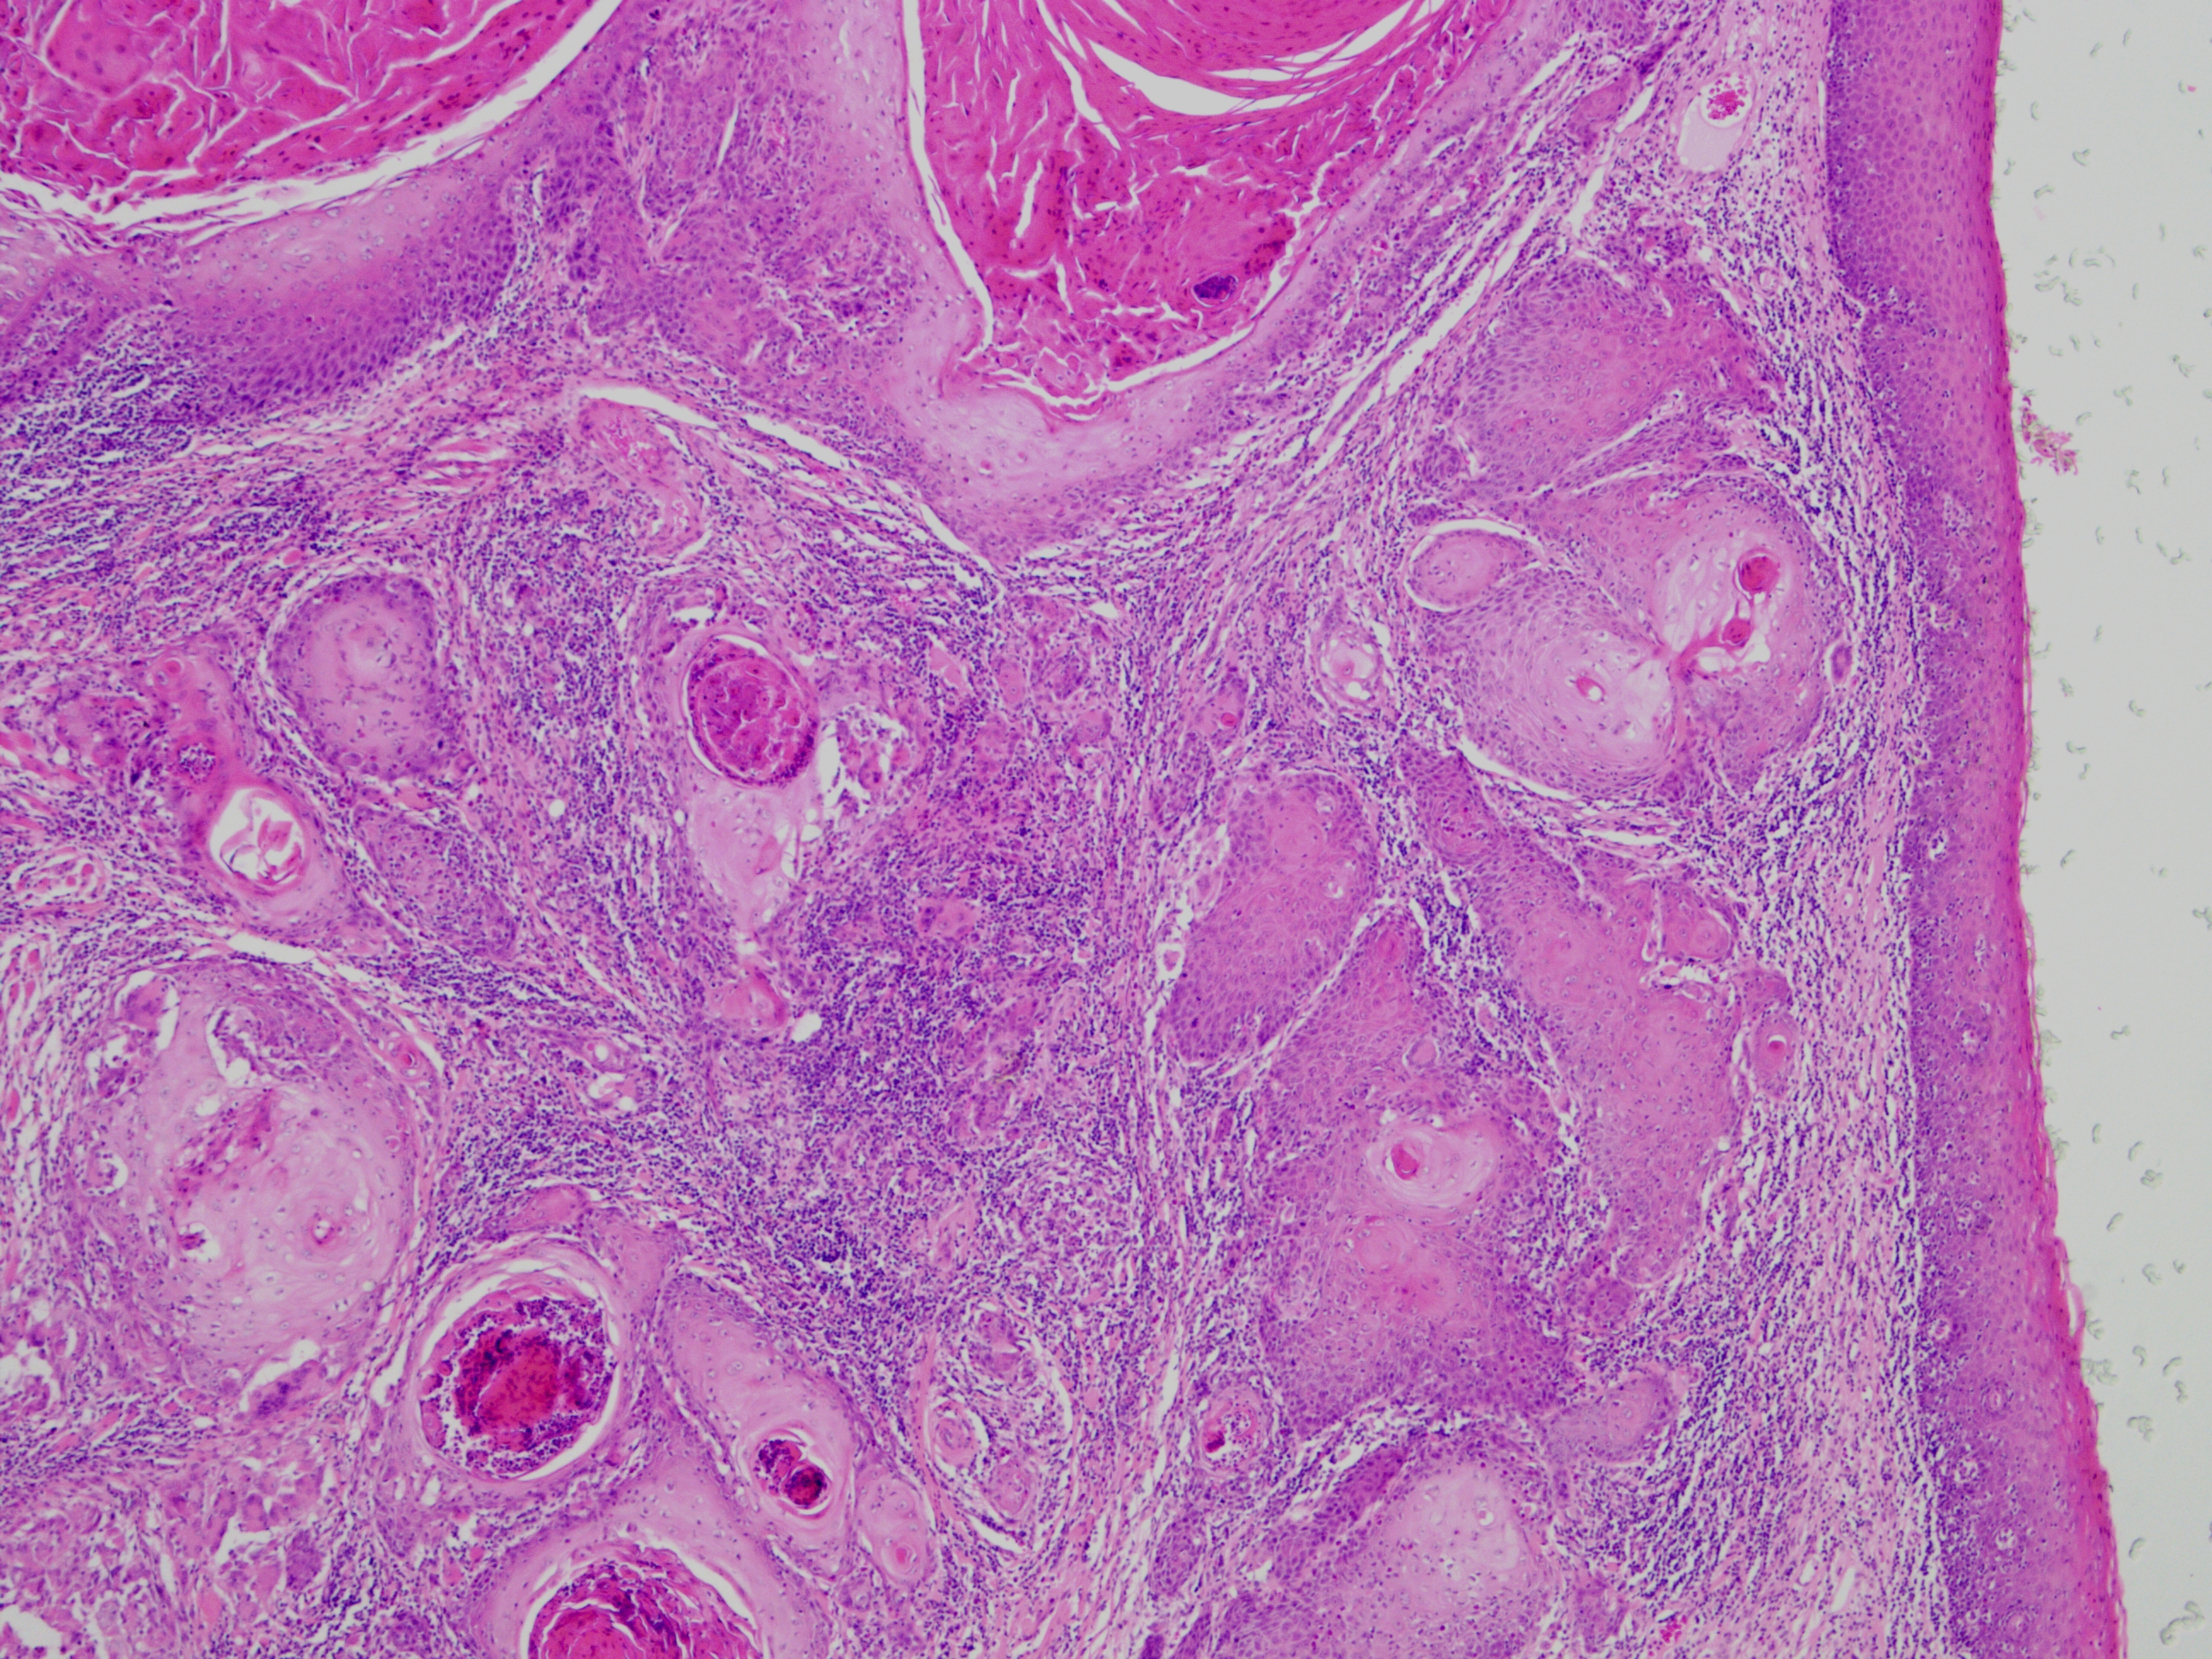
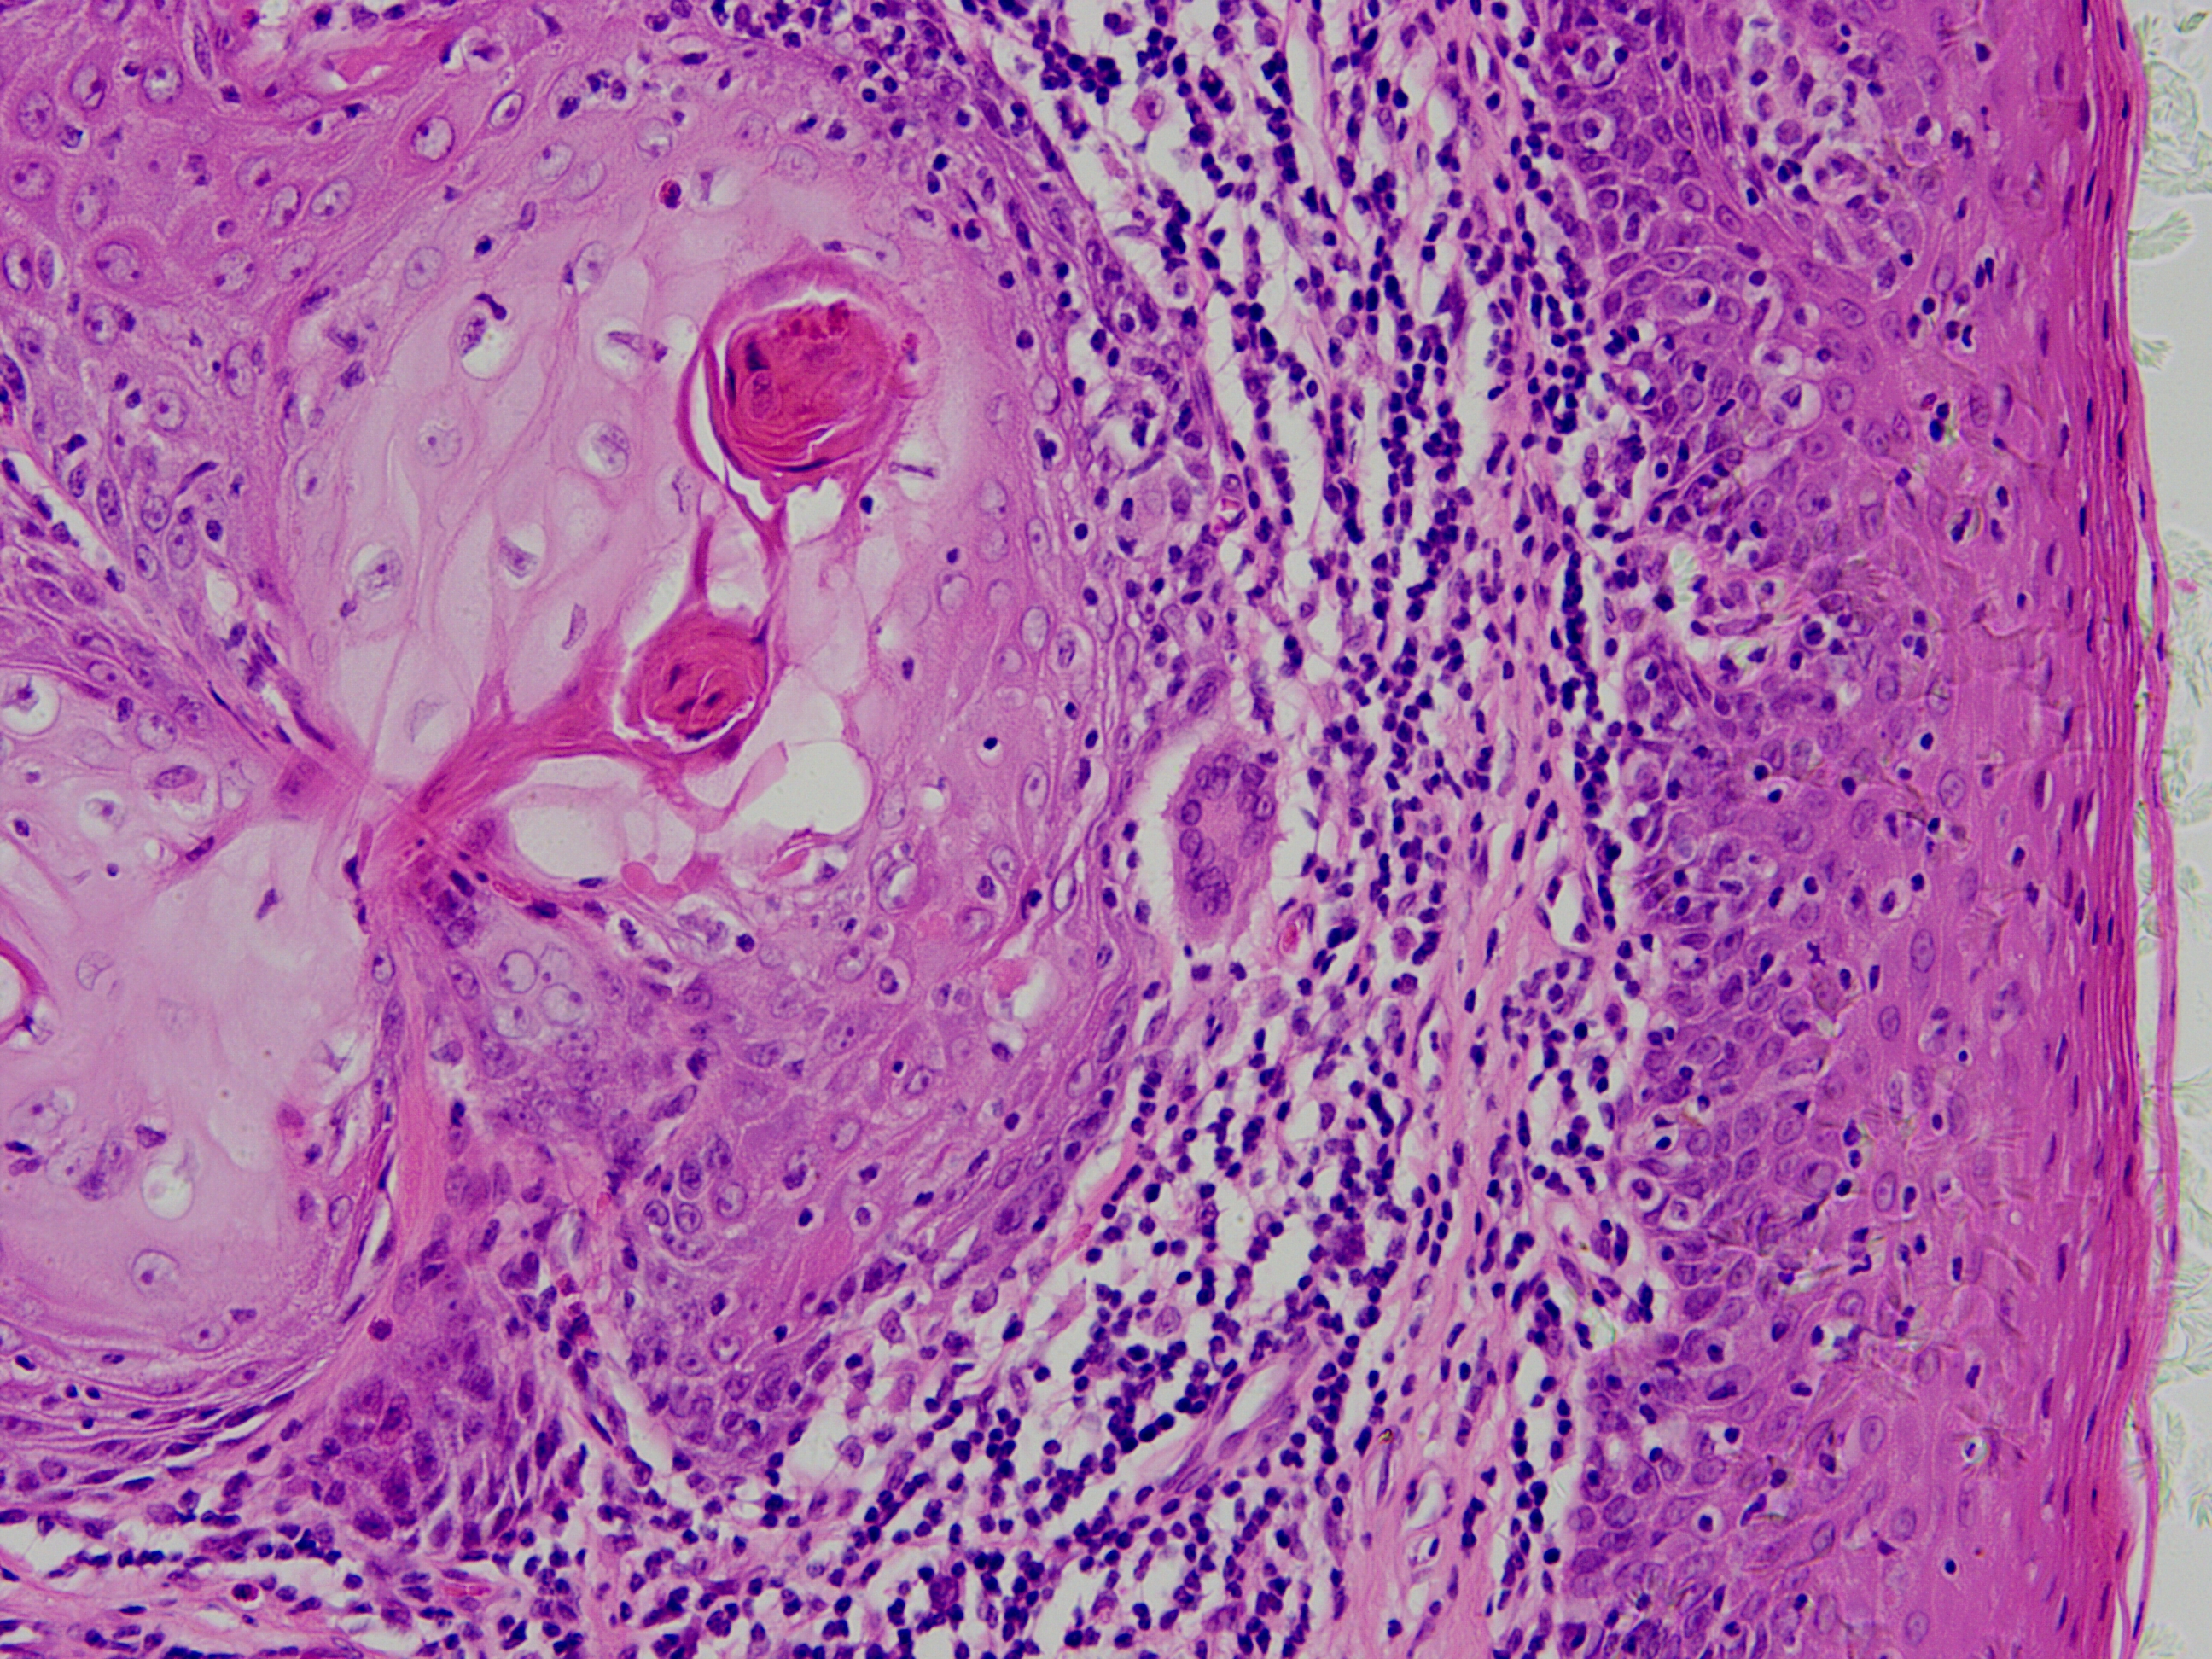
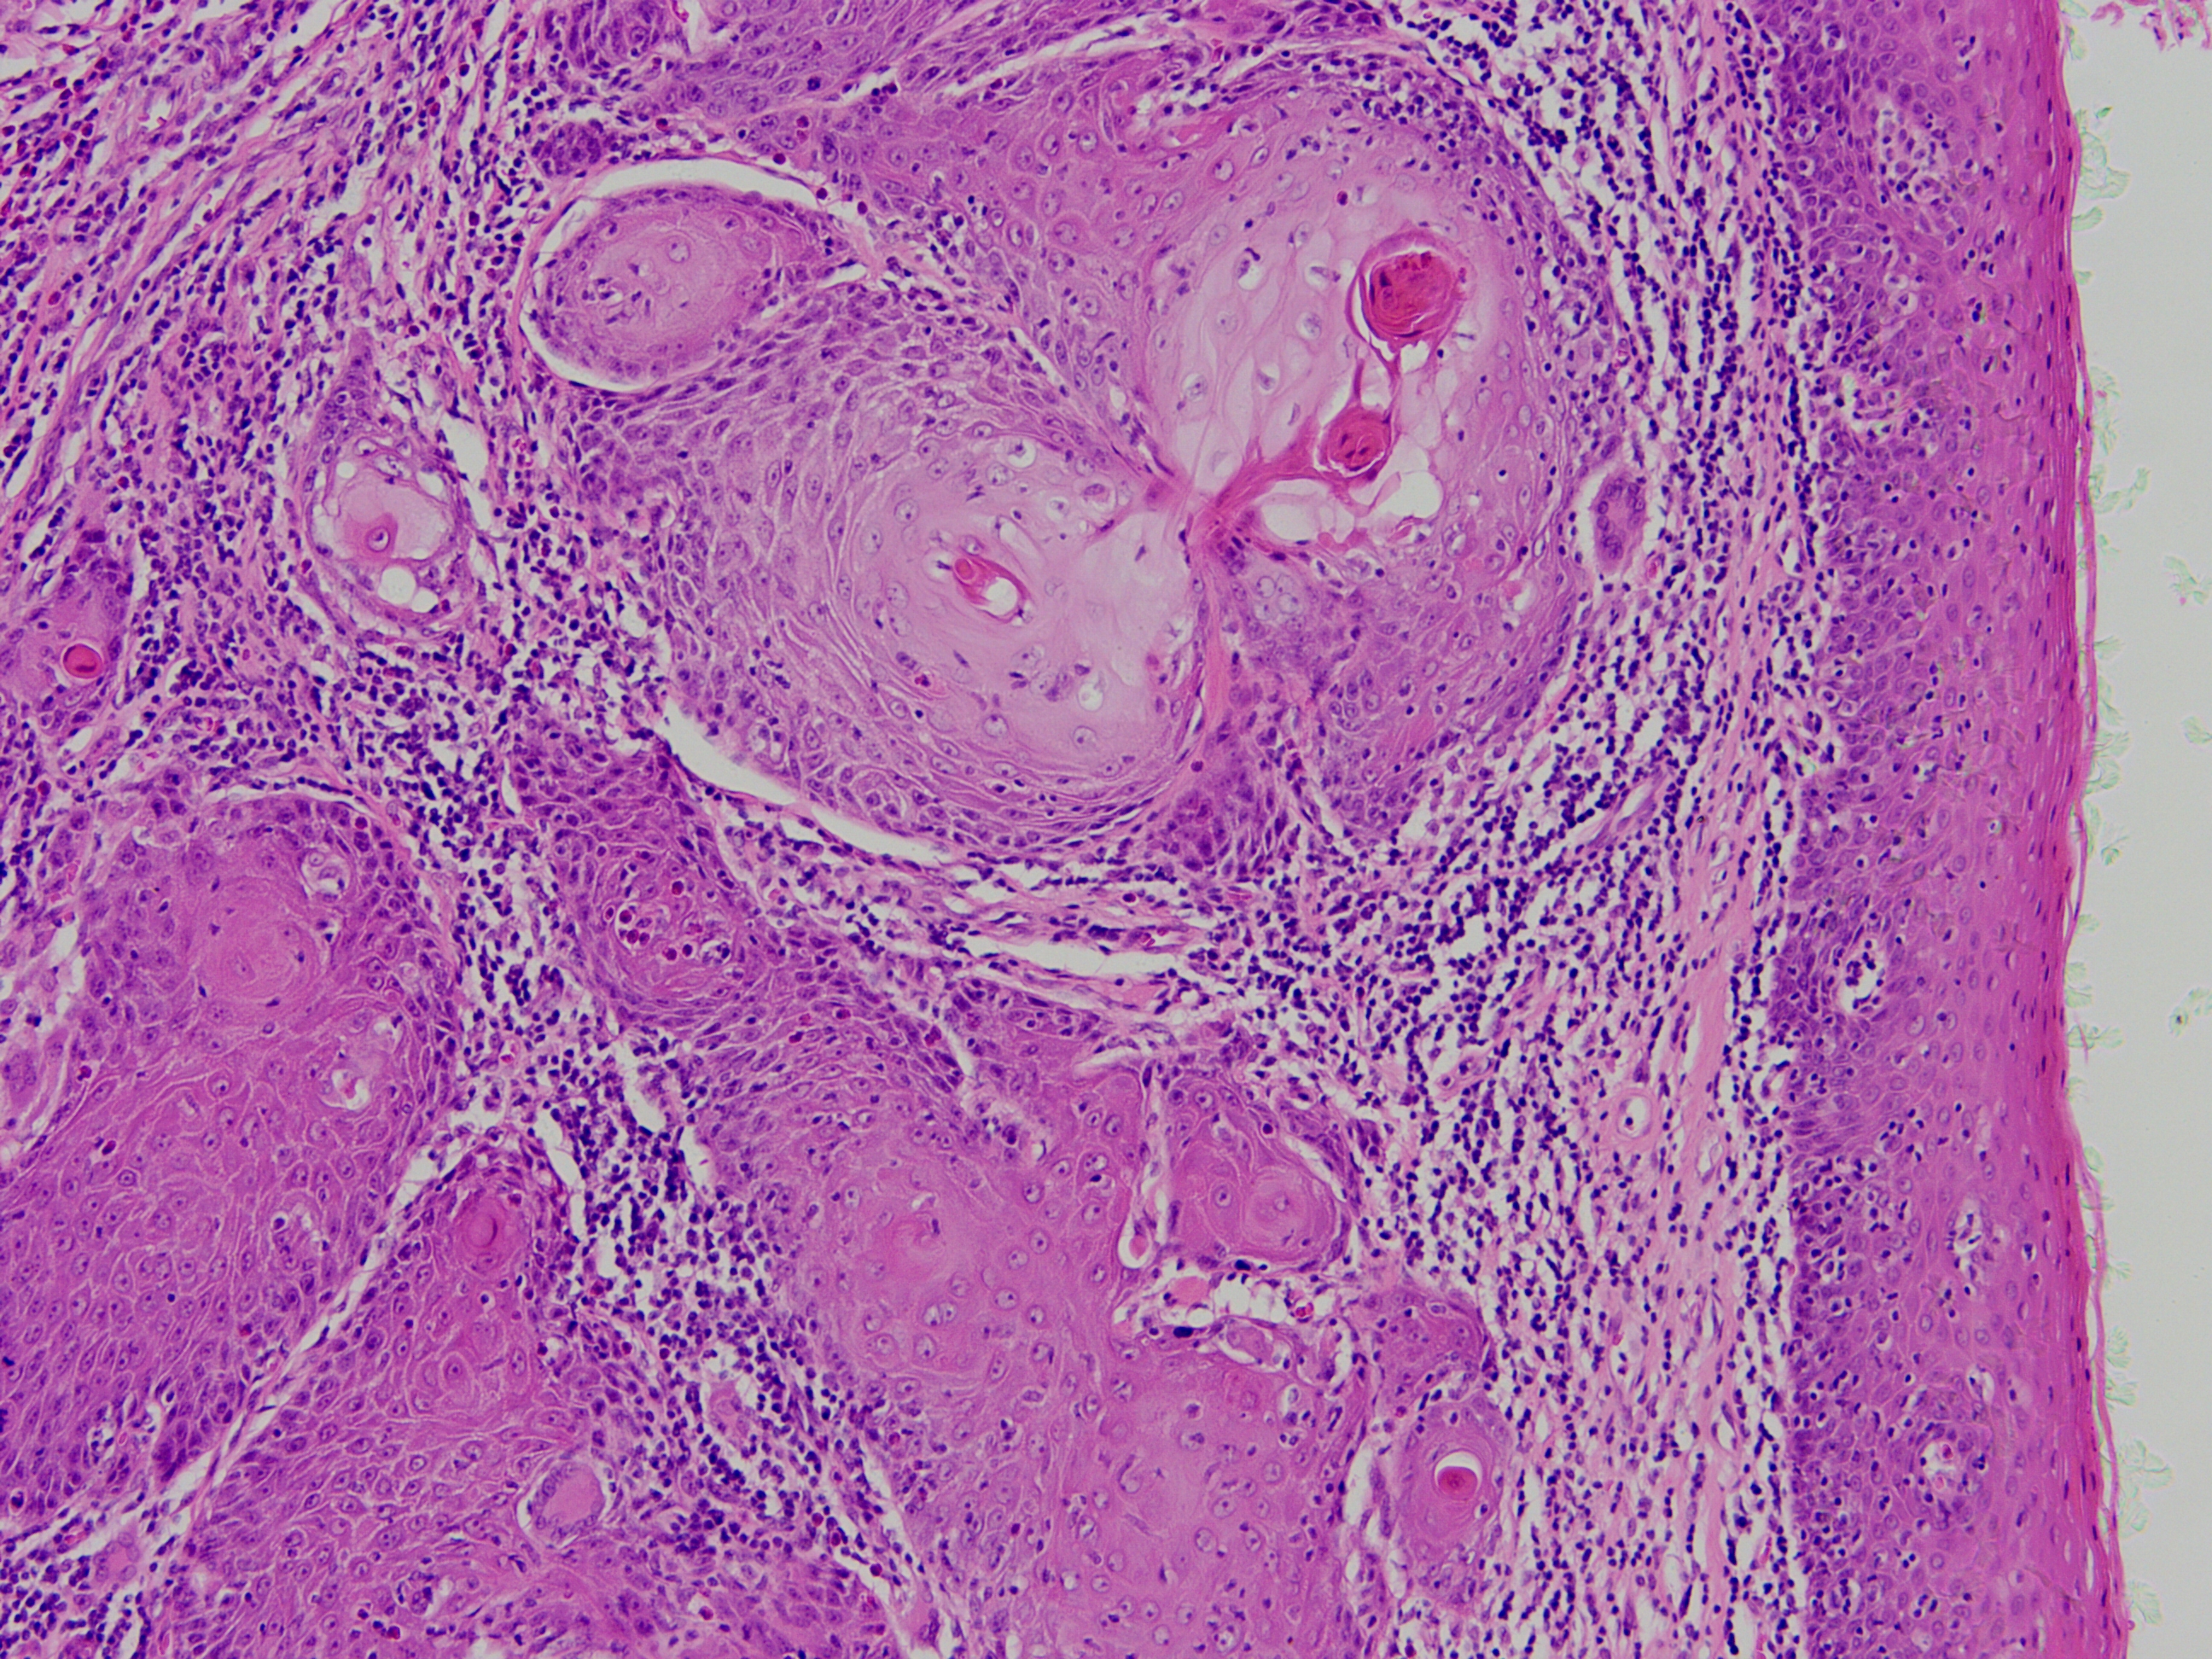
Hematoxylin and eosin section from the tongue, with the lesion photographed through the microscope at ×40, ×200 and ×100, in that order.
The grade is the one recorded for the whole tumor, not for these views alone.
{
  "diagnosis": "squamous cell carcinoma",
  "differentiation": "well differentiated"
}